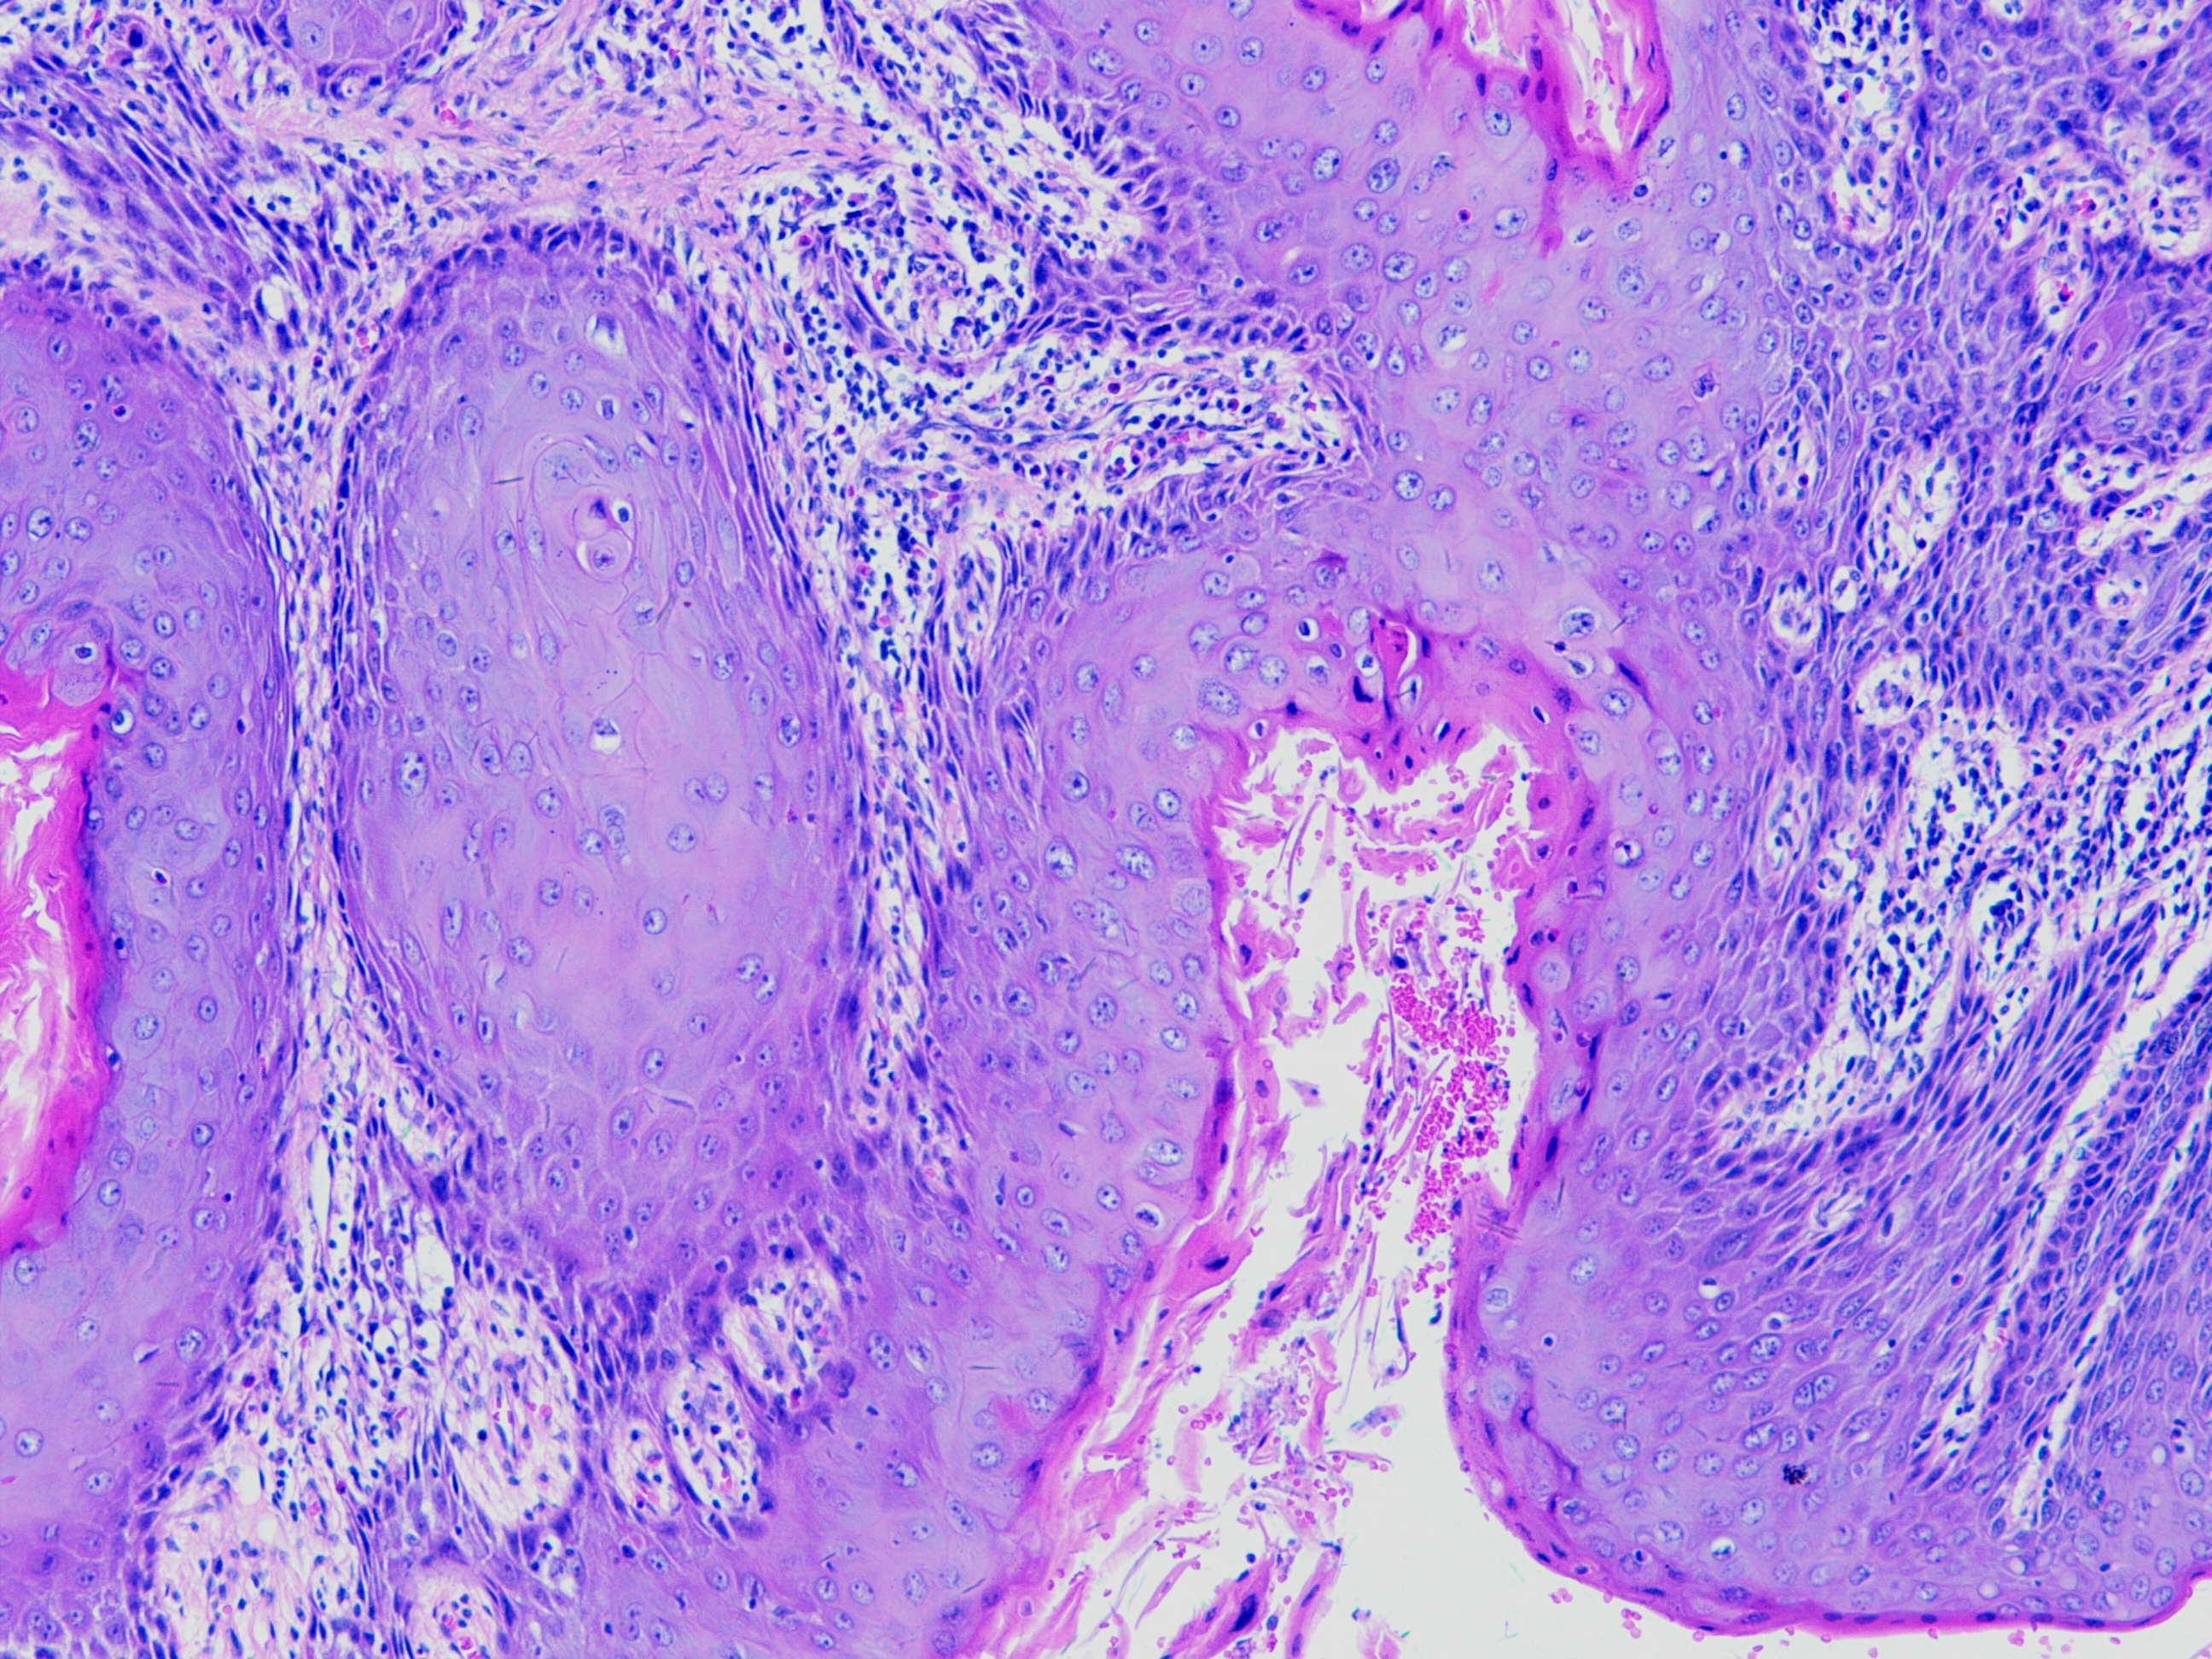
(H&E, 10x objective)
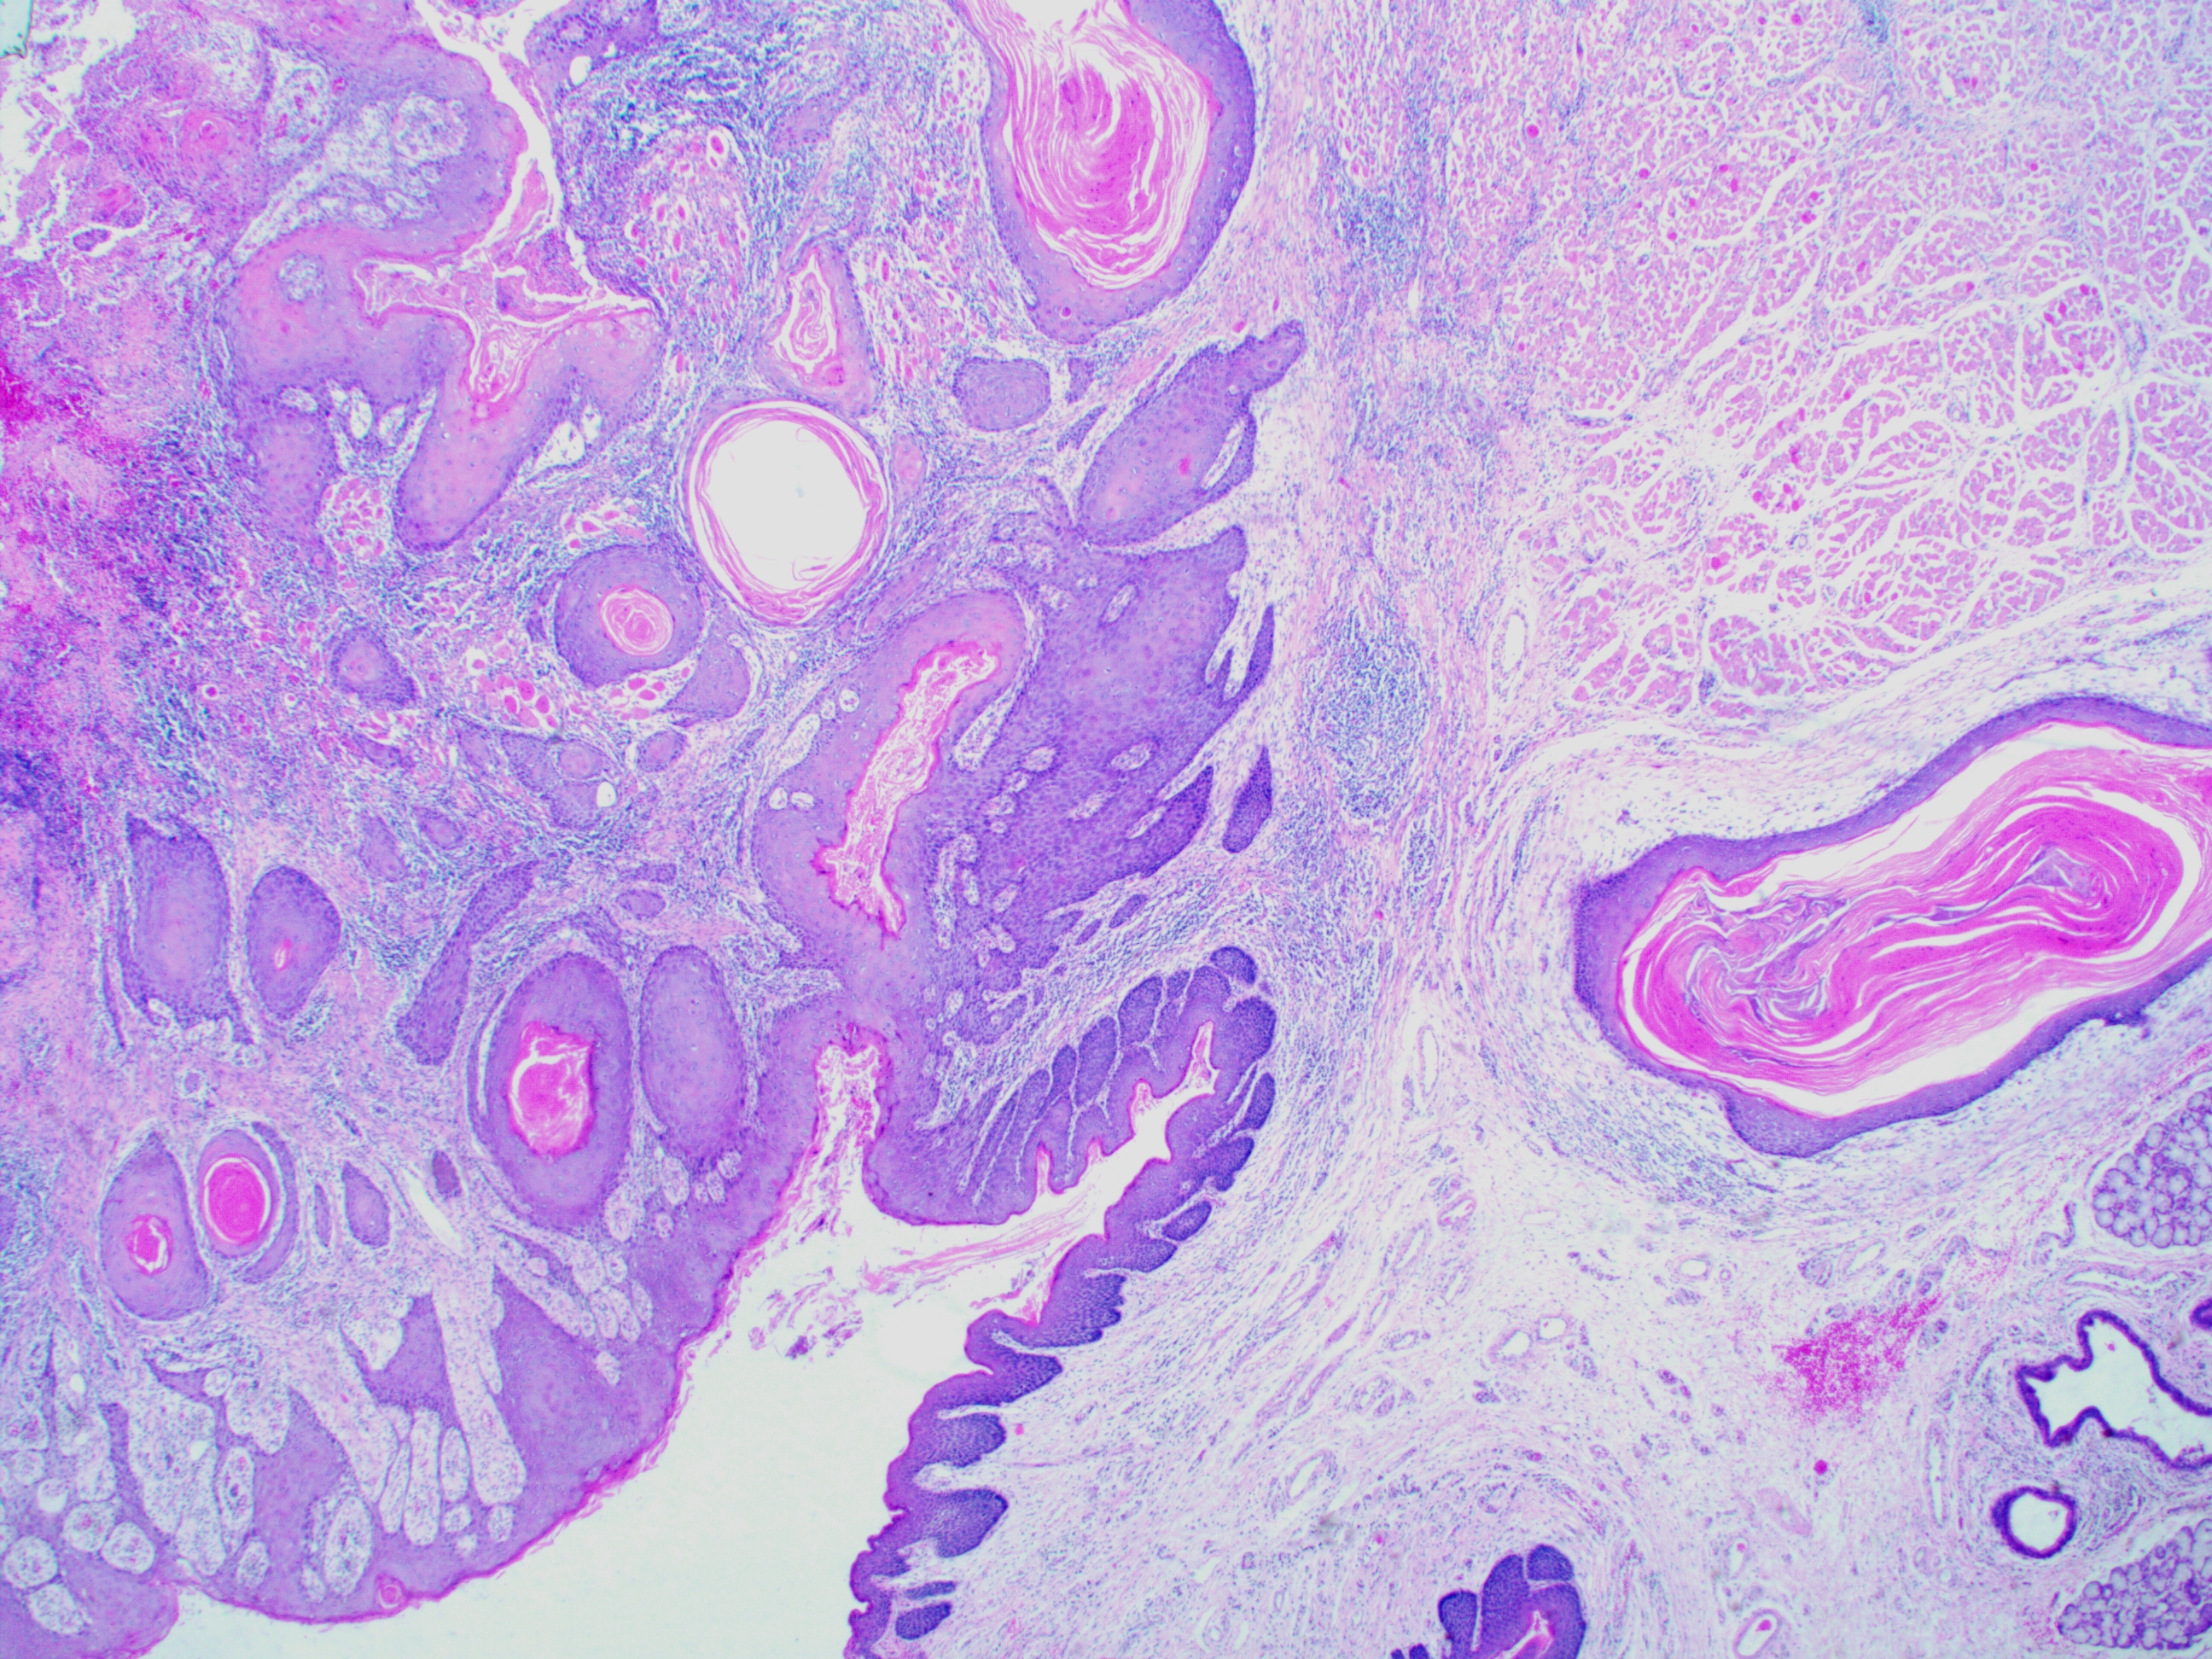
(H&E, 2x objective)
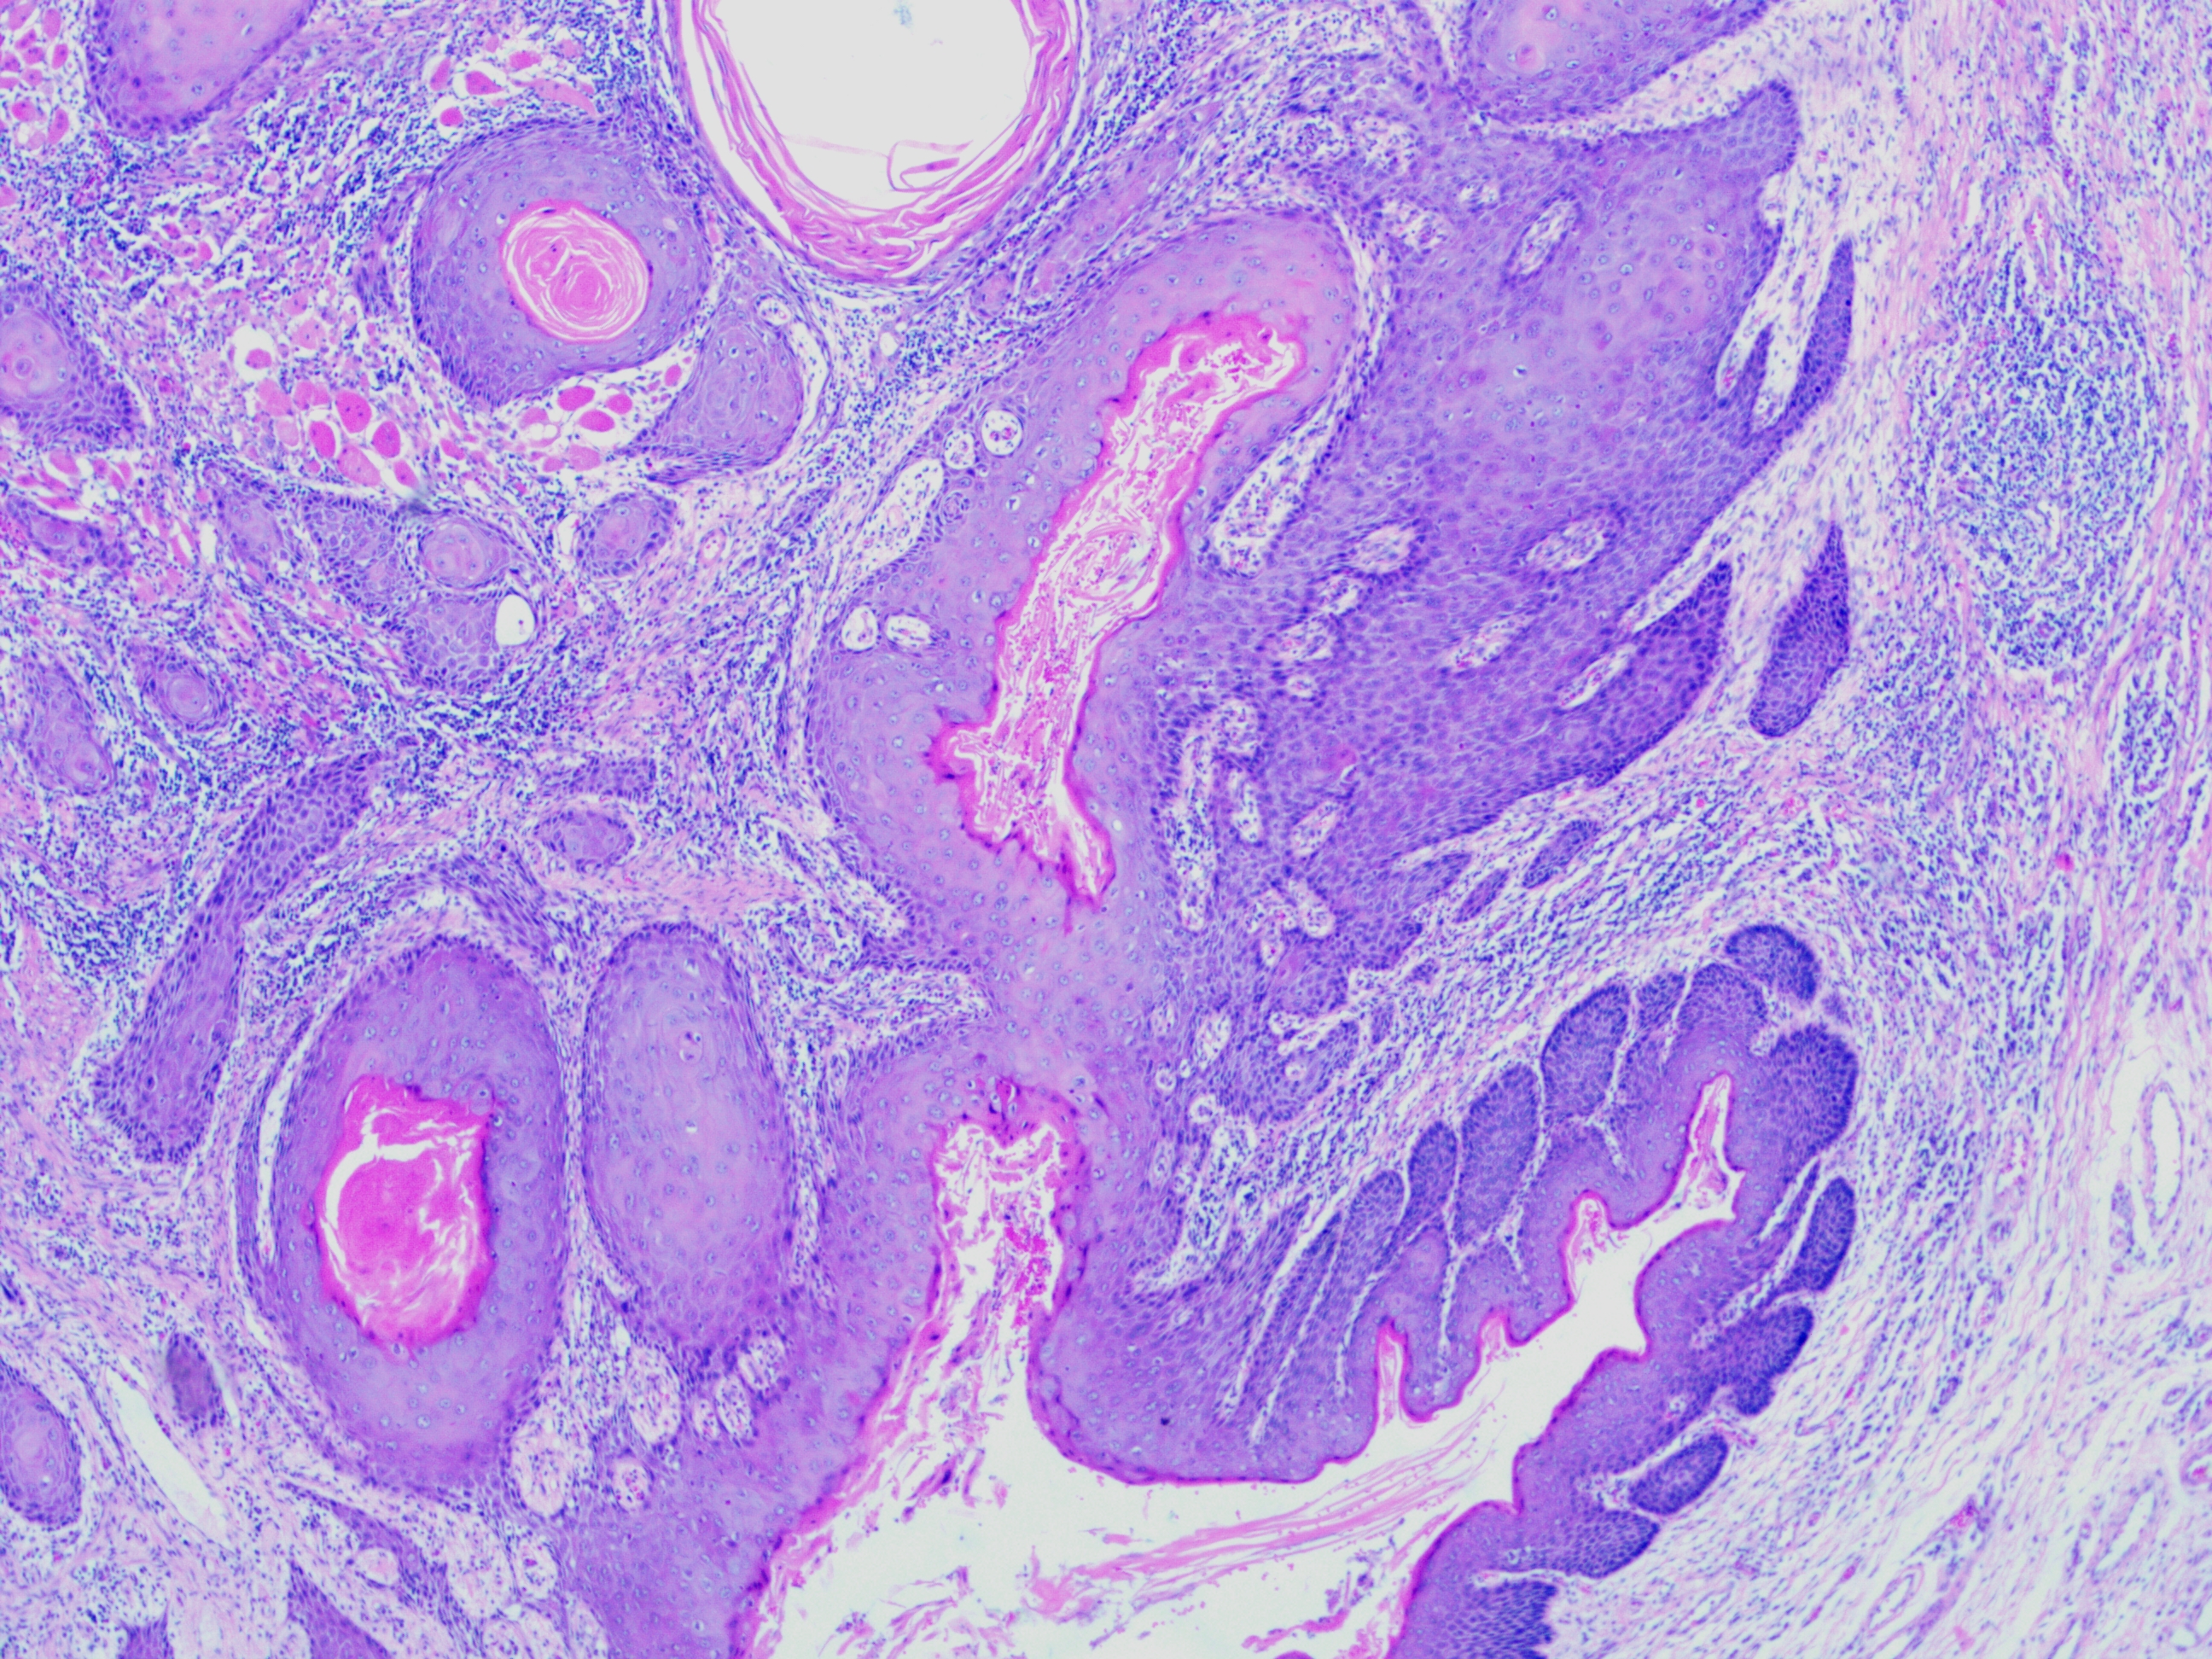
(H&E, 4x objective)
H&E section from the tongue showing the lesion.
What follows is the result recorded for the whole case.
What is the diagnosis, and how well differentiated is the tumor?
Well differentiated squamous cell carcinoma of the tongue.